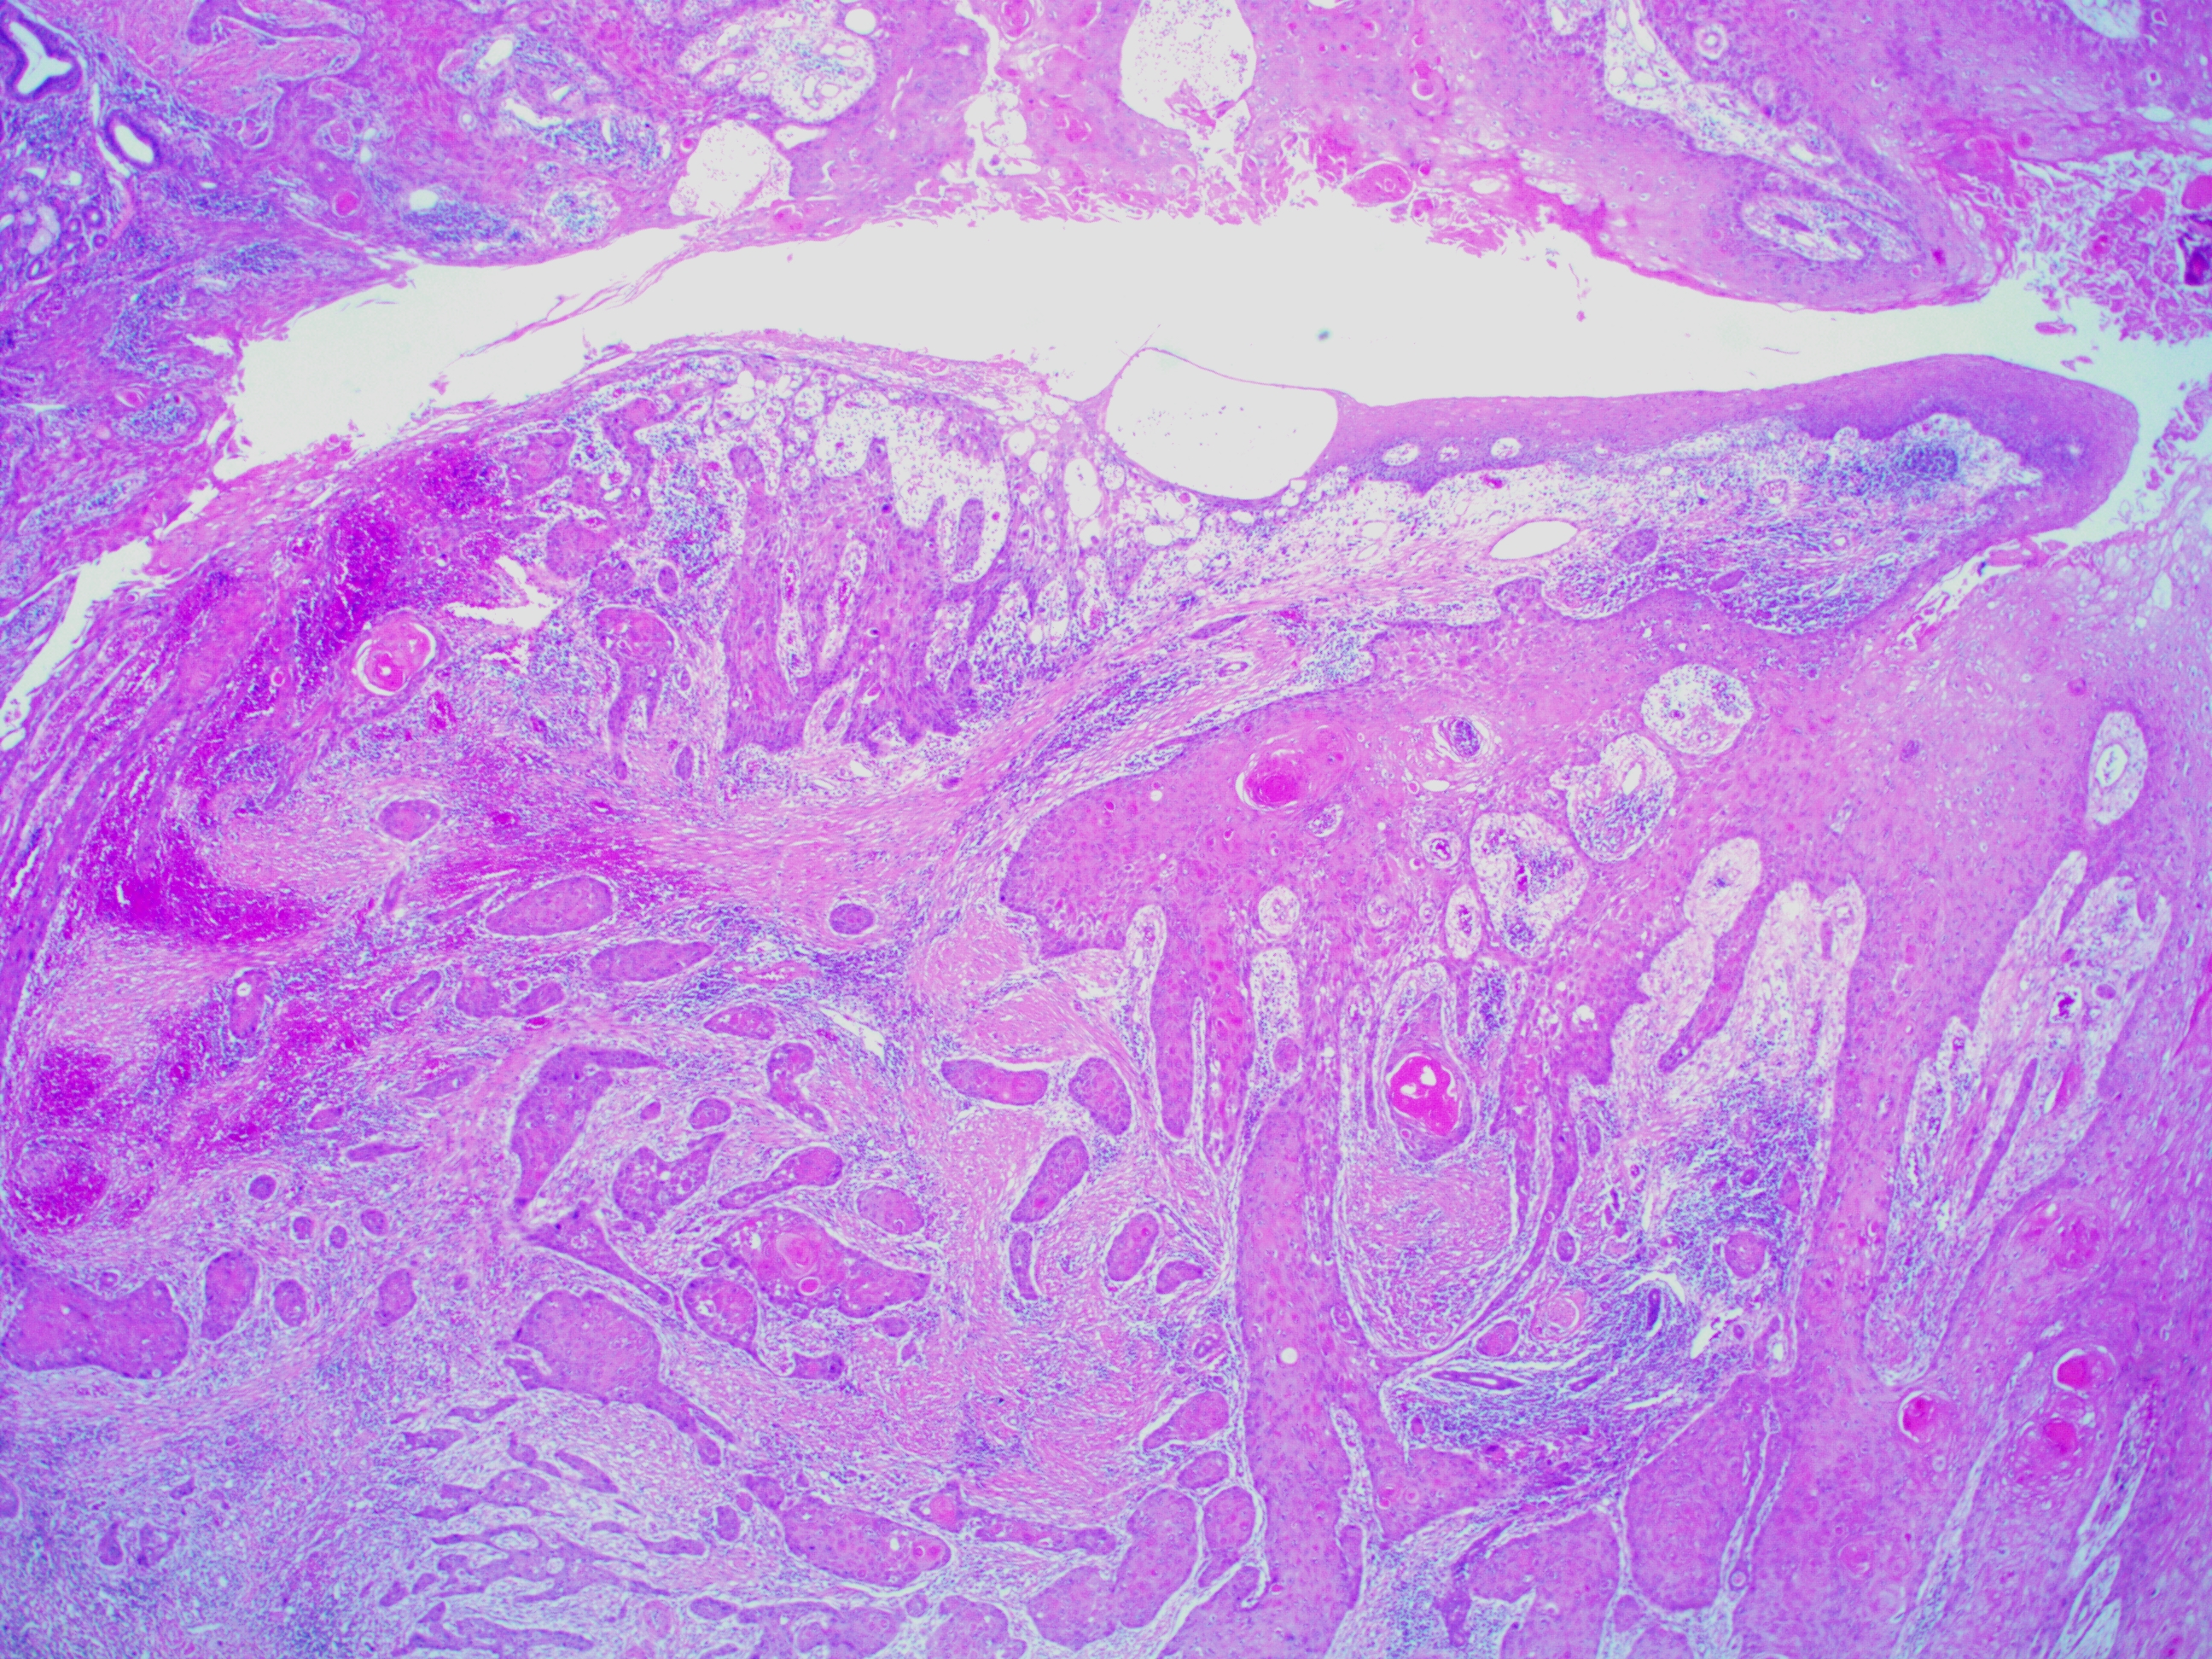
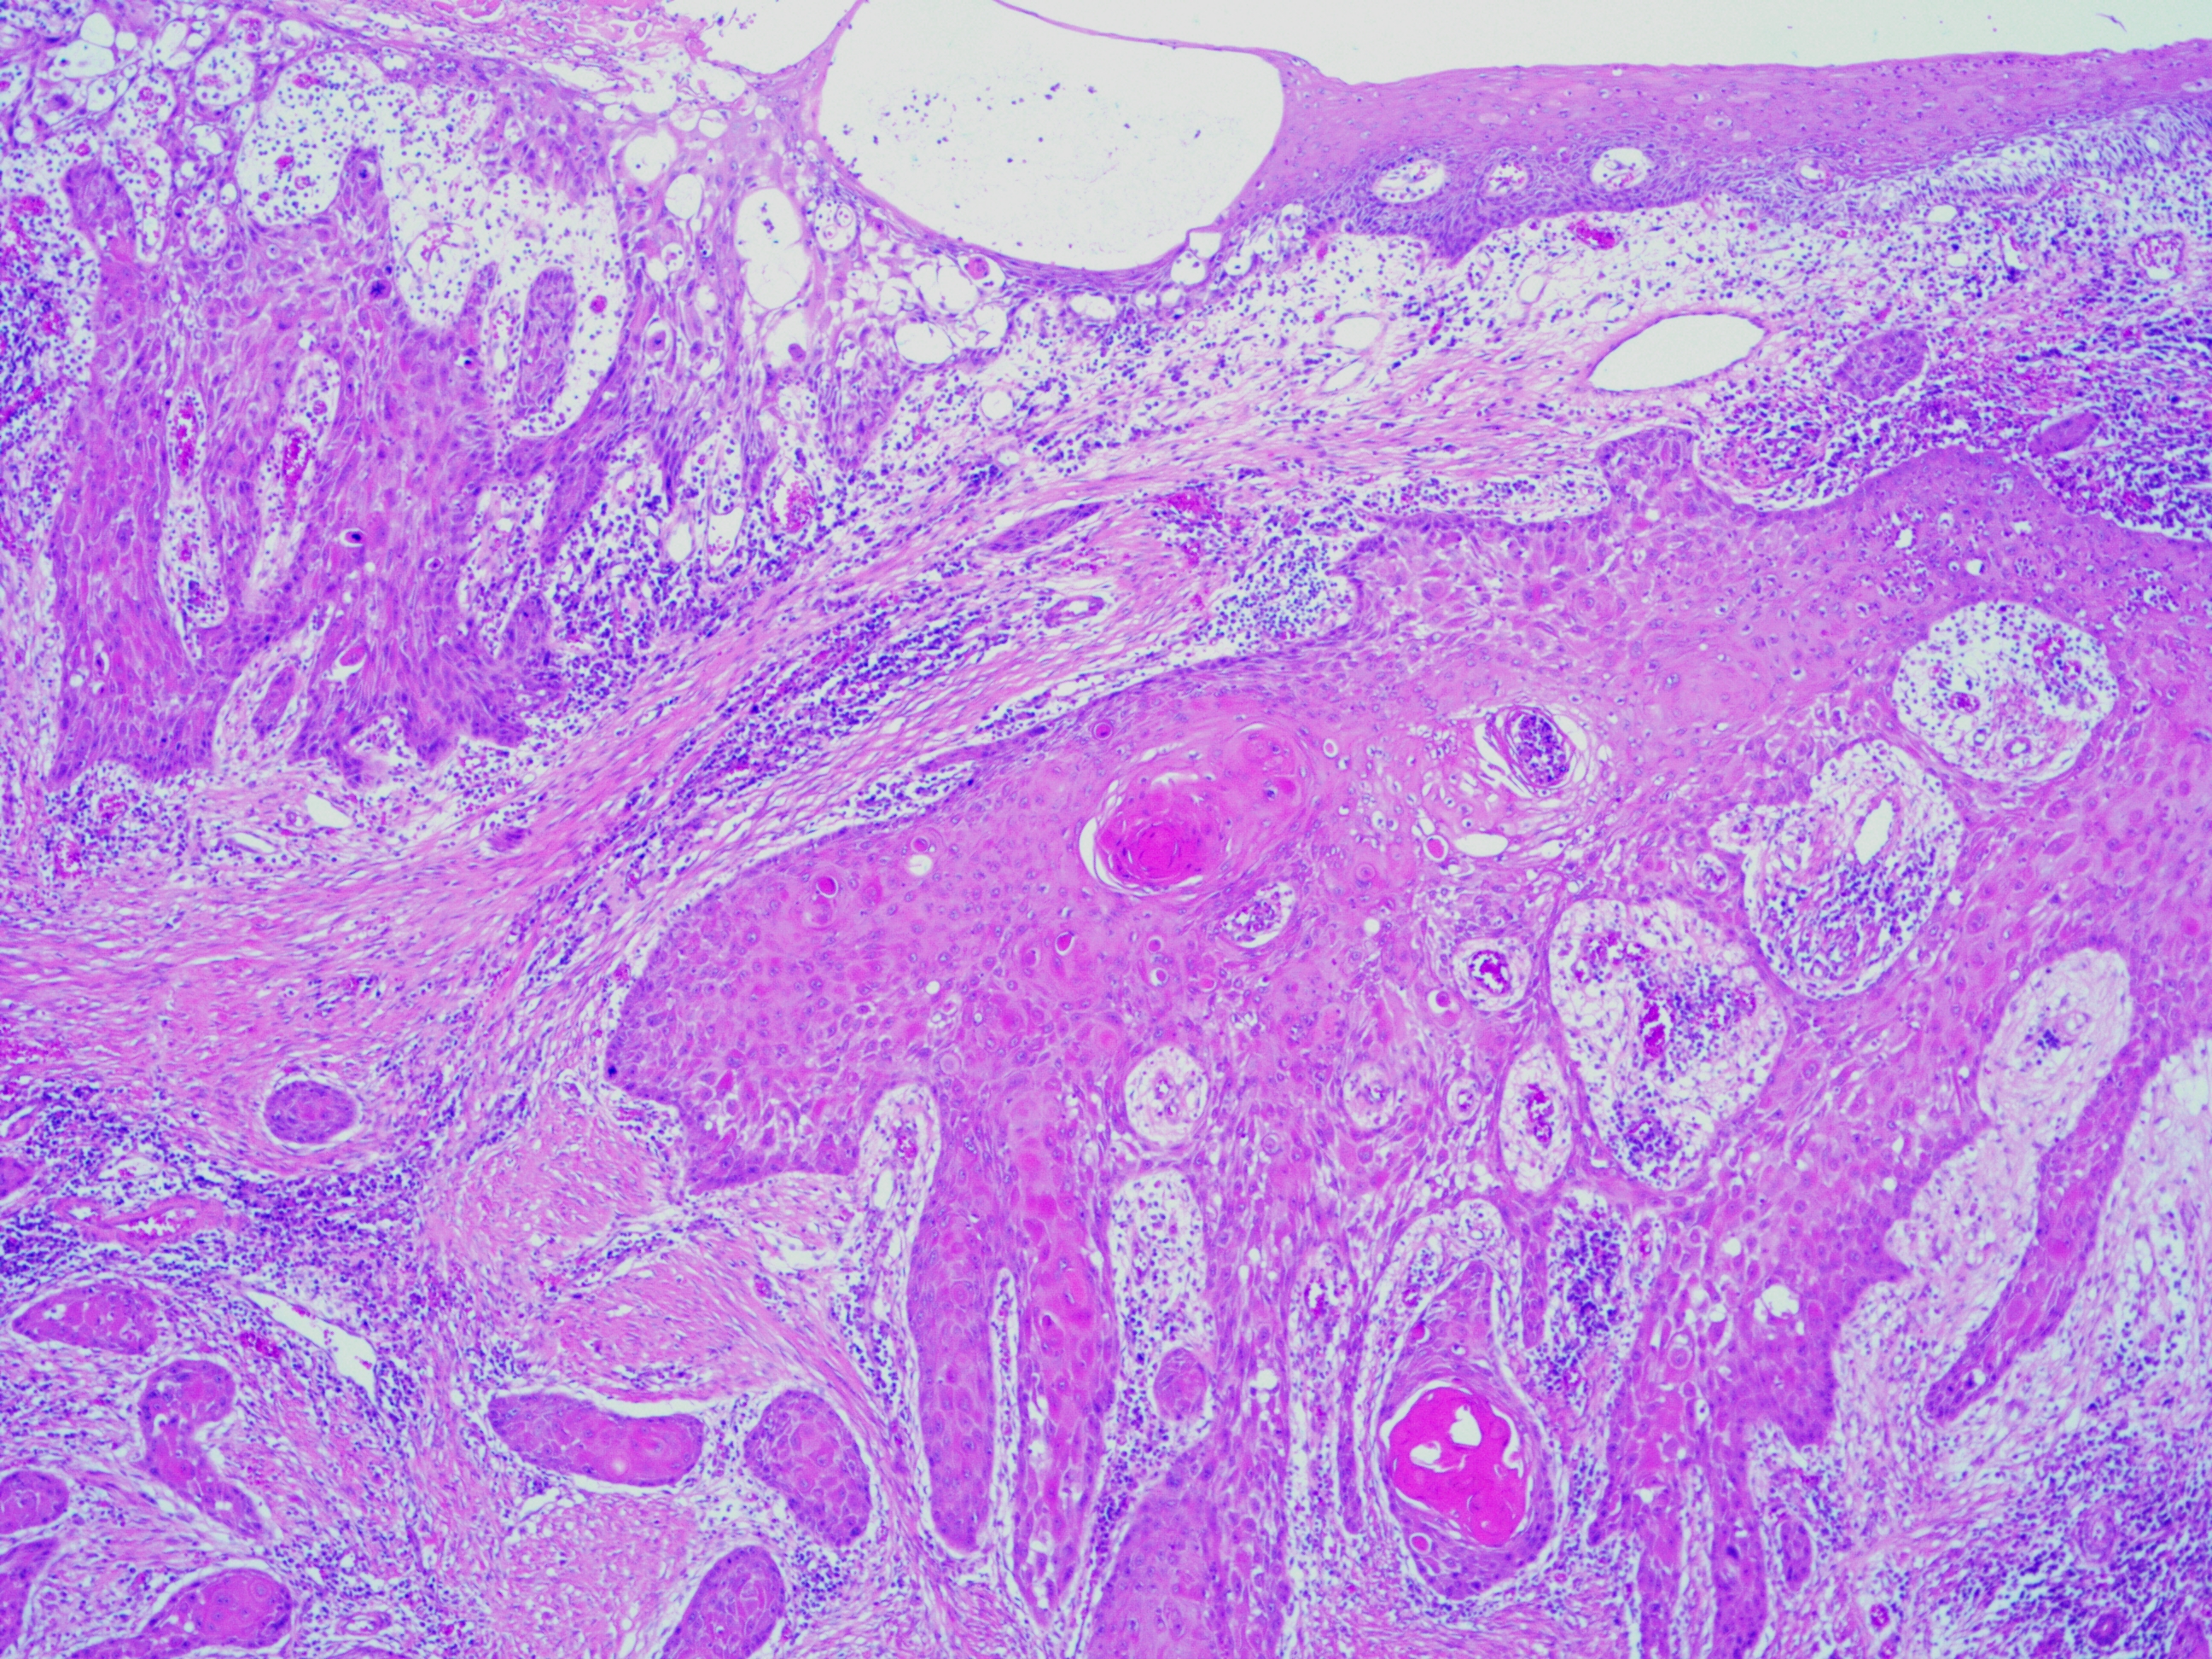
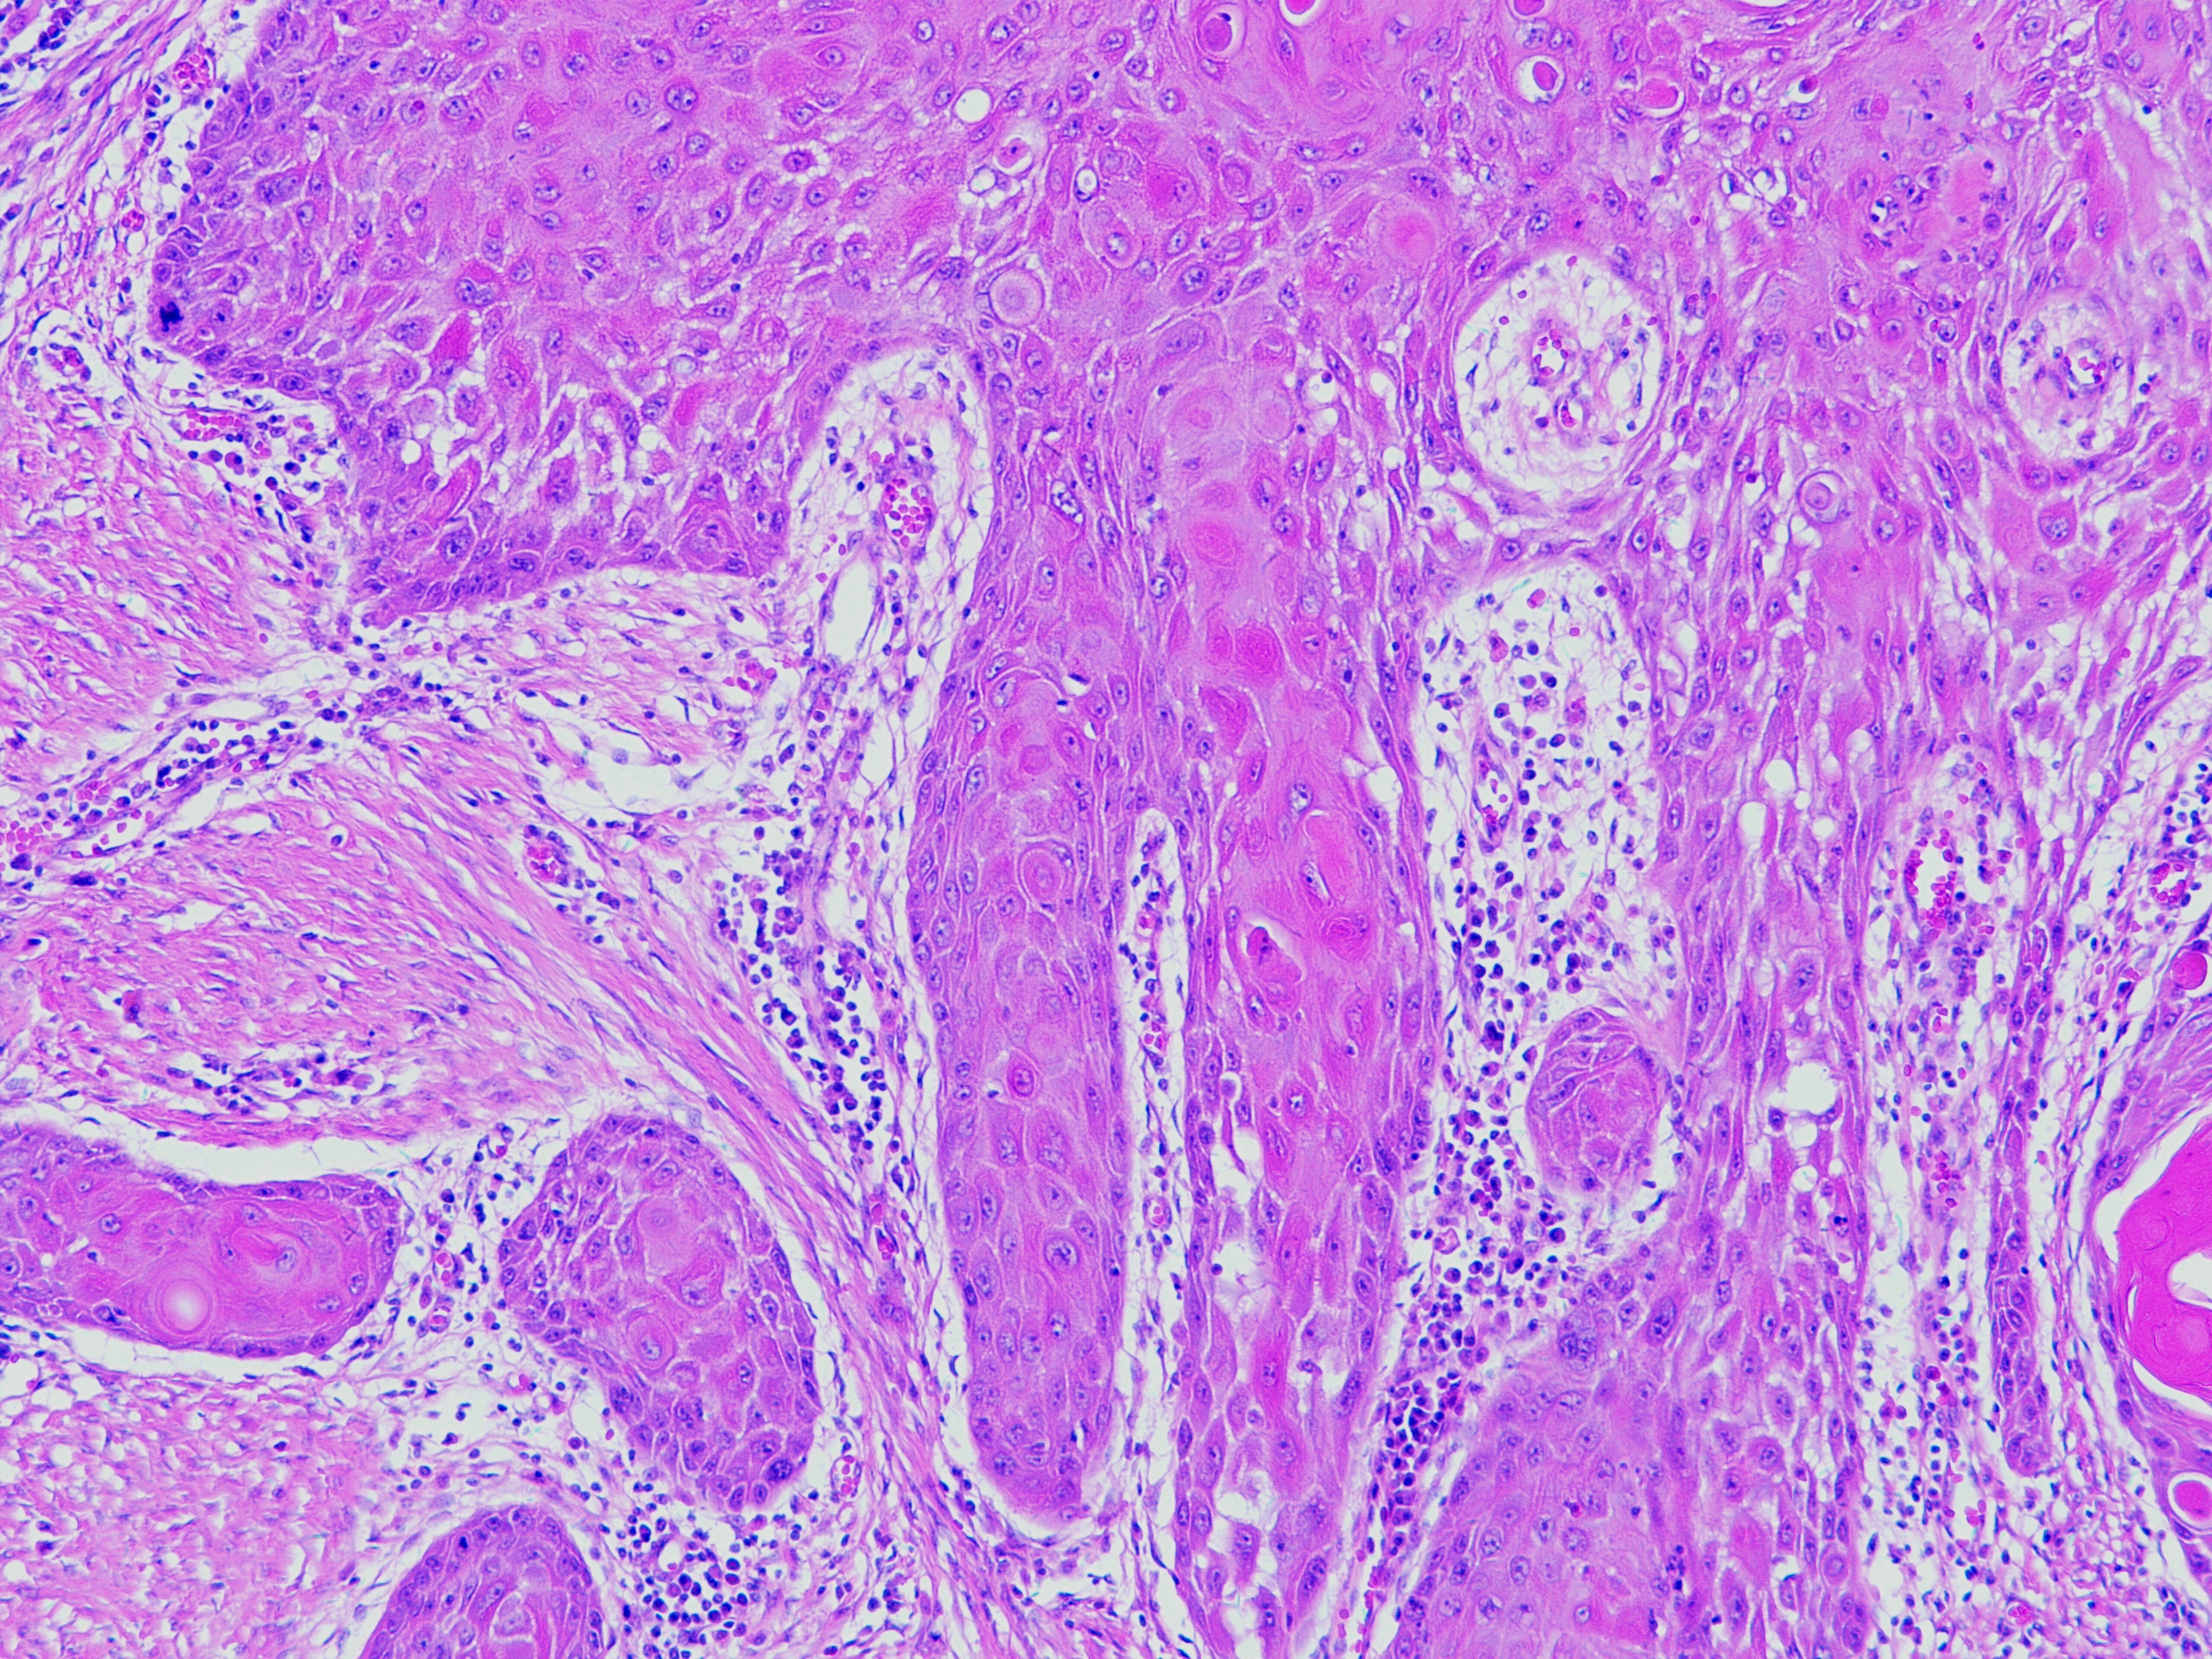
Three microscope photos at ×20, ×40 and ×100, in that order: a lesion removed from the tongue, stained with H&E, showing the tumor.
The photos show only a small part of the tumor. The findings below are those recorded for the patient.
The recorded diagnosis is well differentiated oral squamous cell carcinoma. The record shows no perineural invasion, intravascular tumor emboli or regional lymph node metastasis. The record gives the resection margin as clear of tumor.